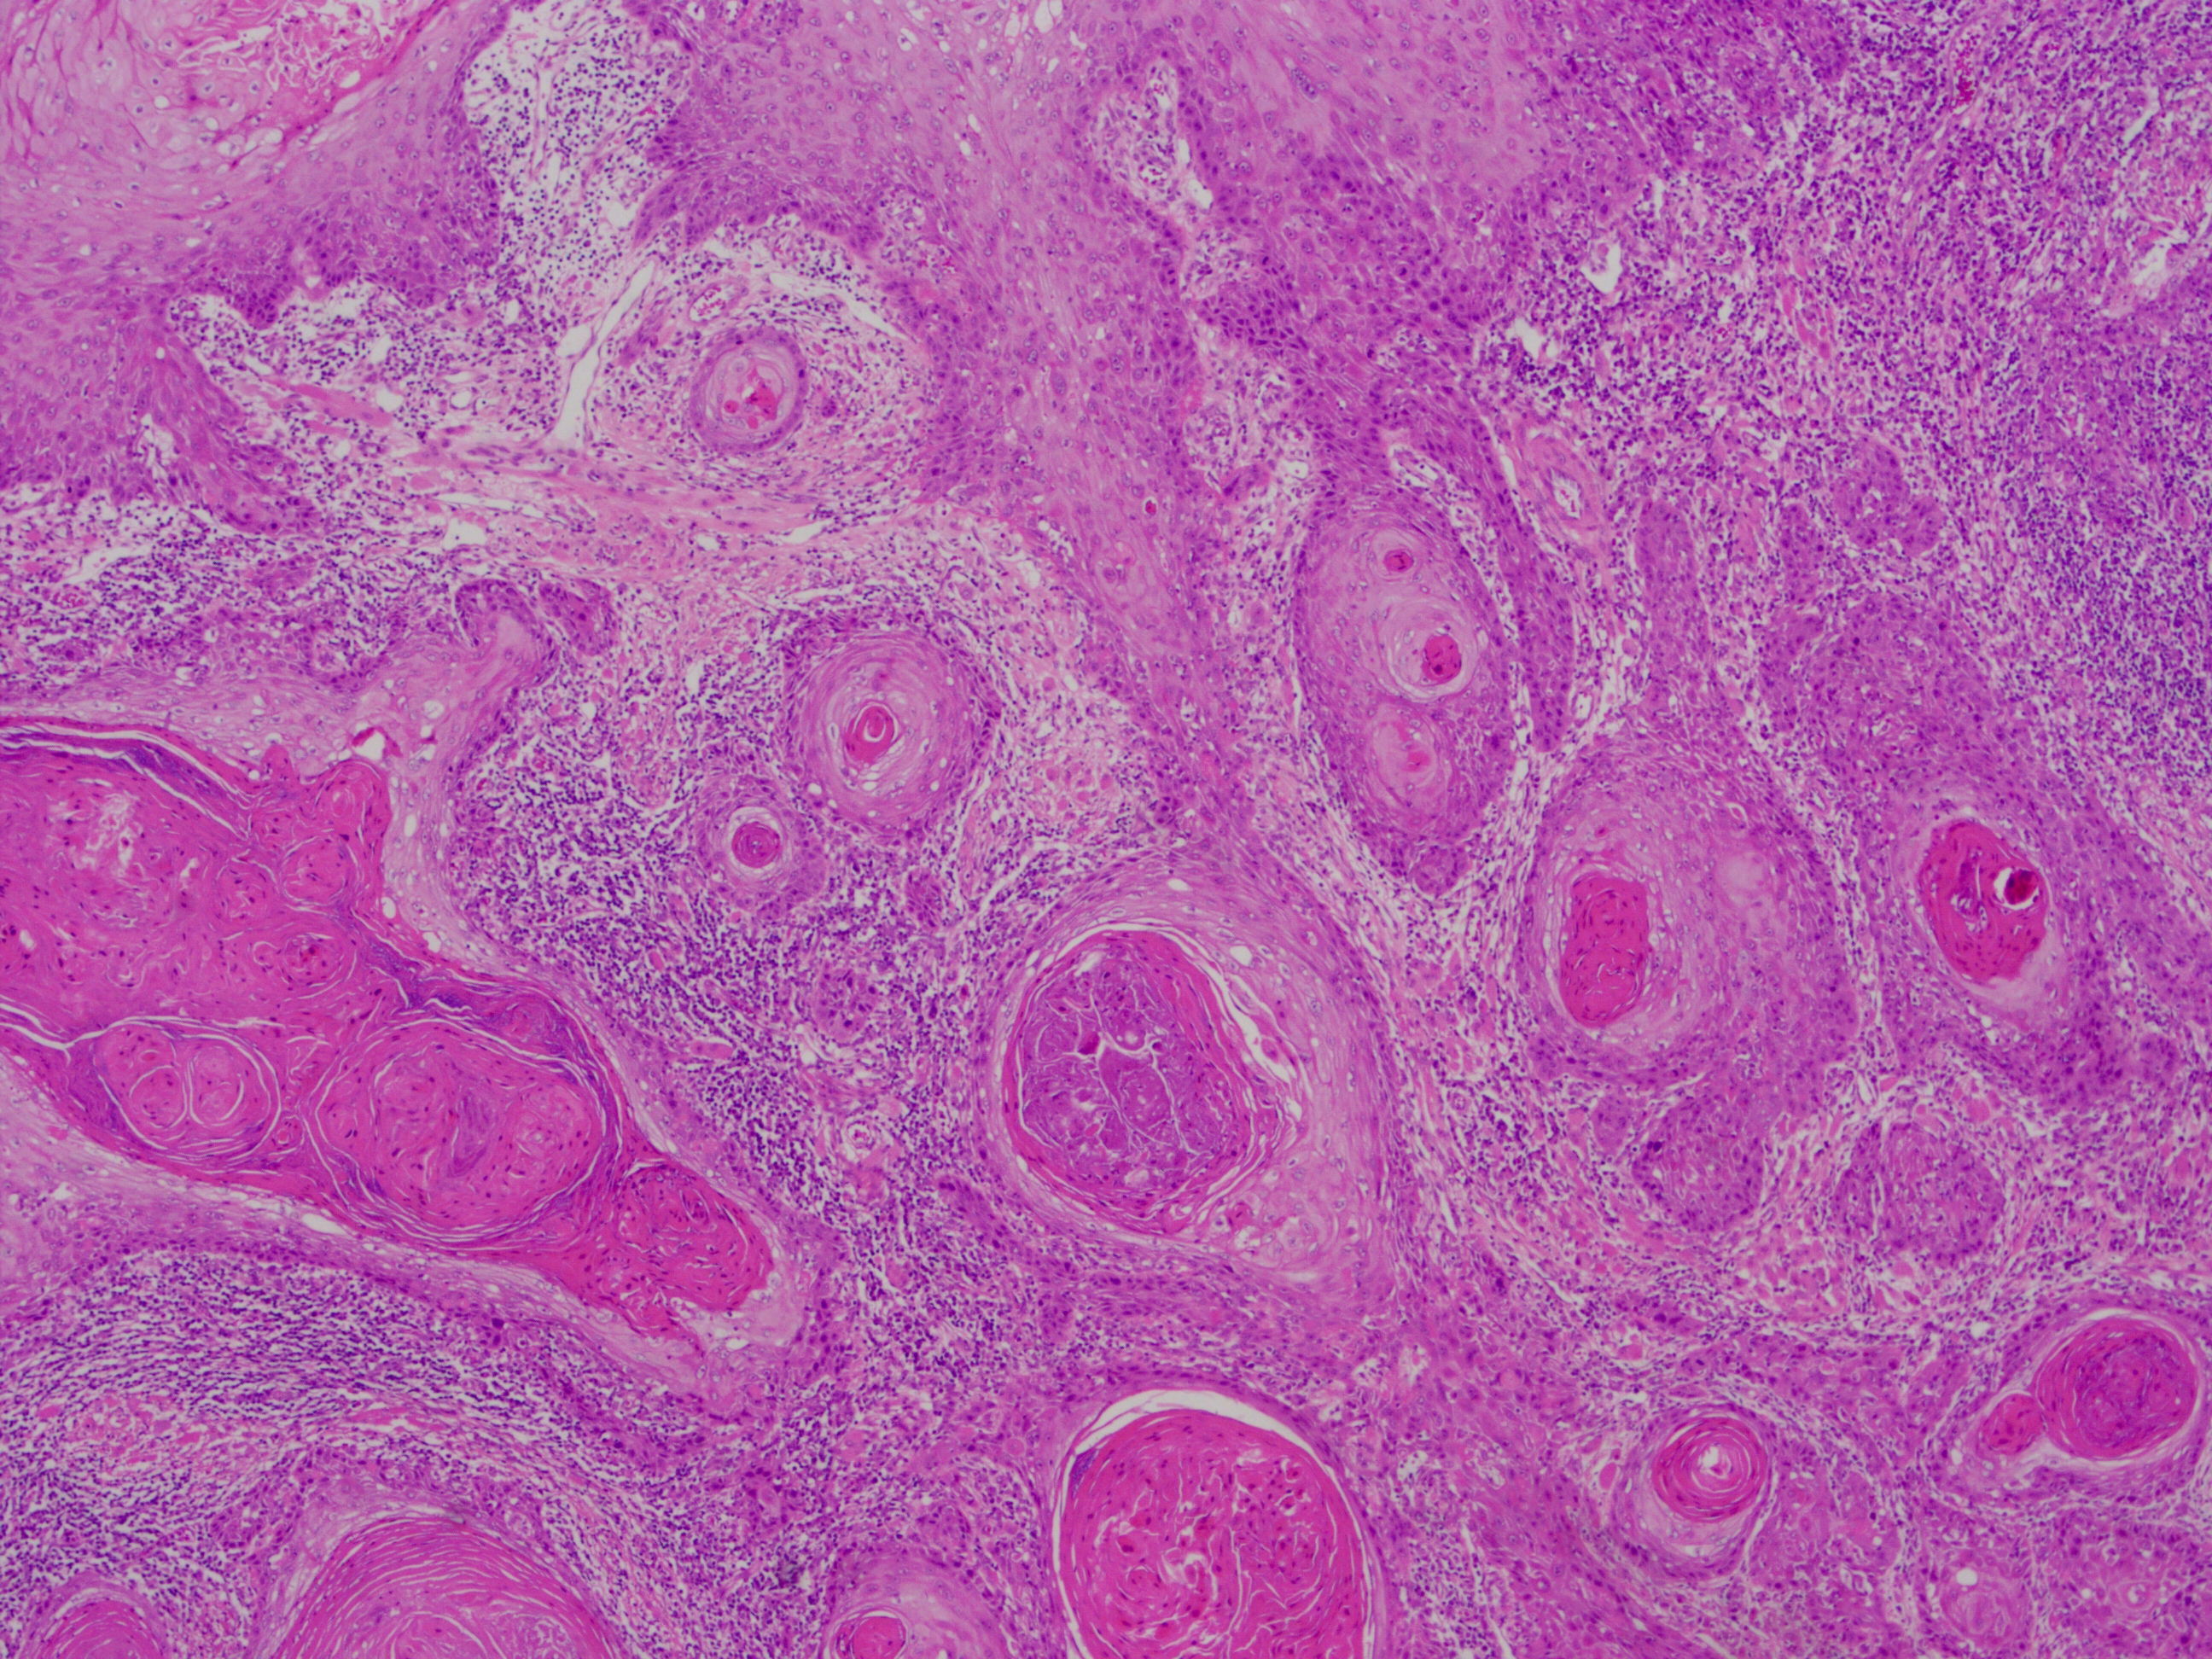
Image 1: H&E stain, original magnification ×40.
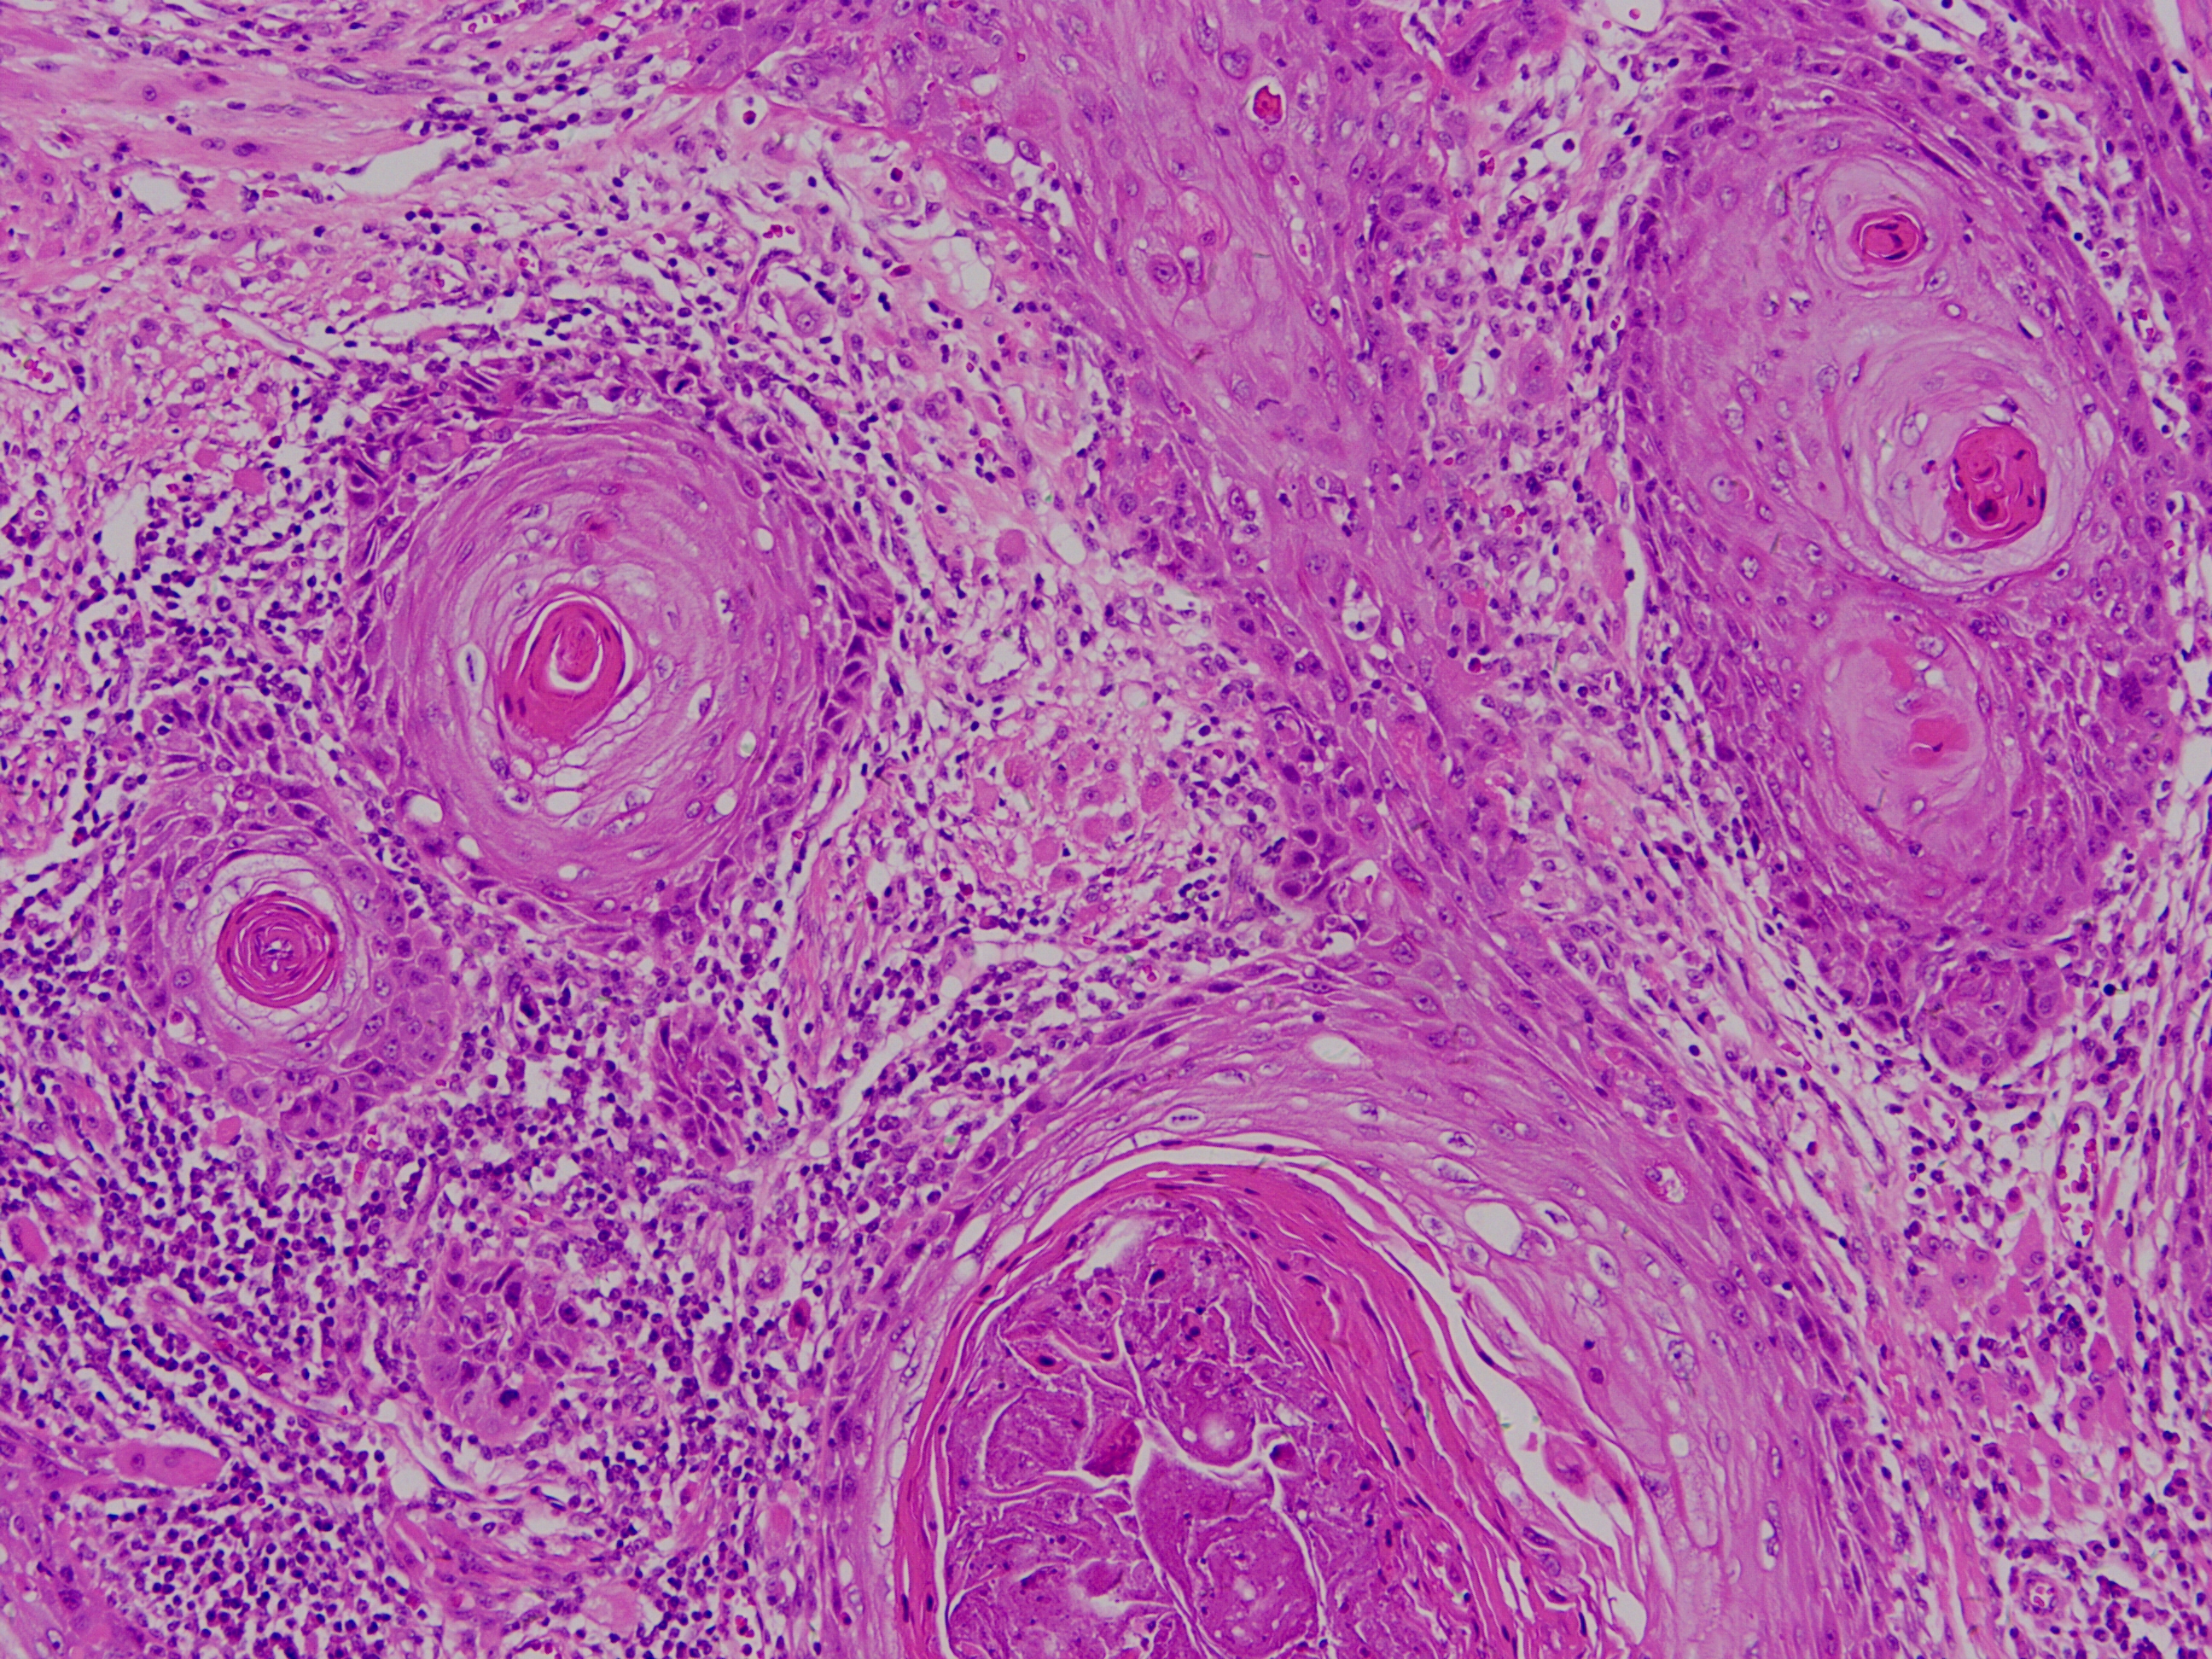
Image 2: H&E stain, original magnification ×100.
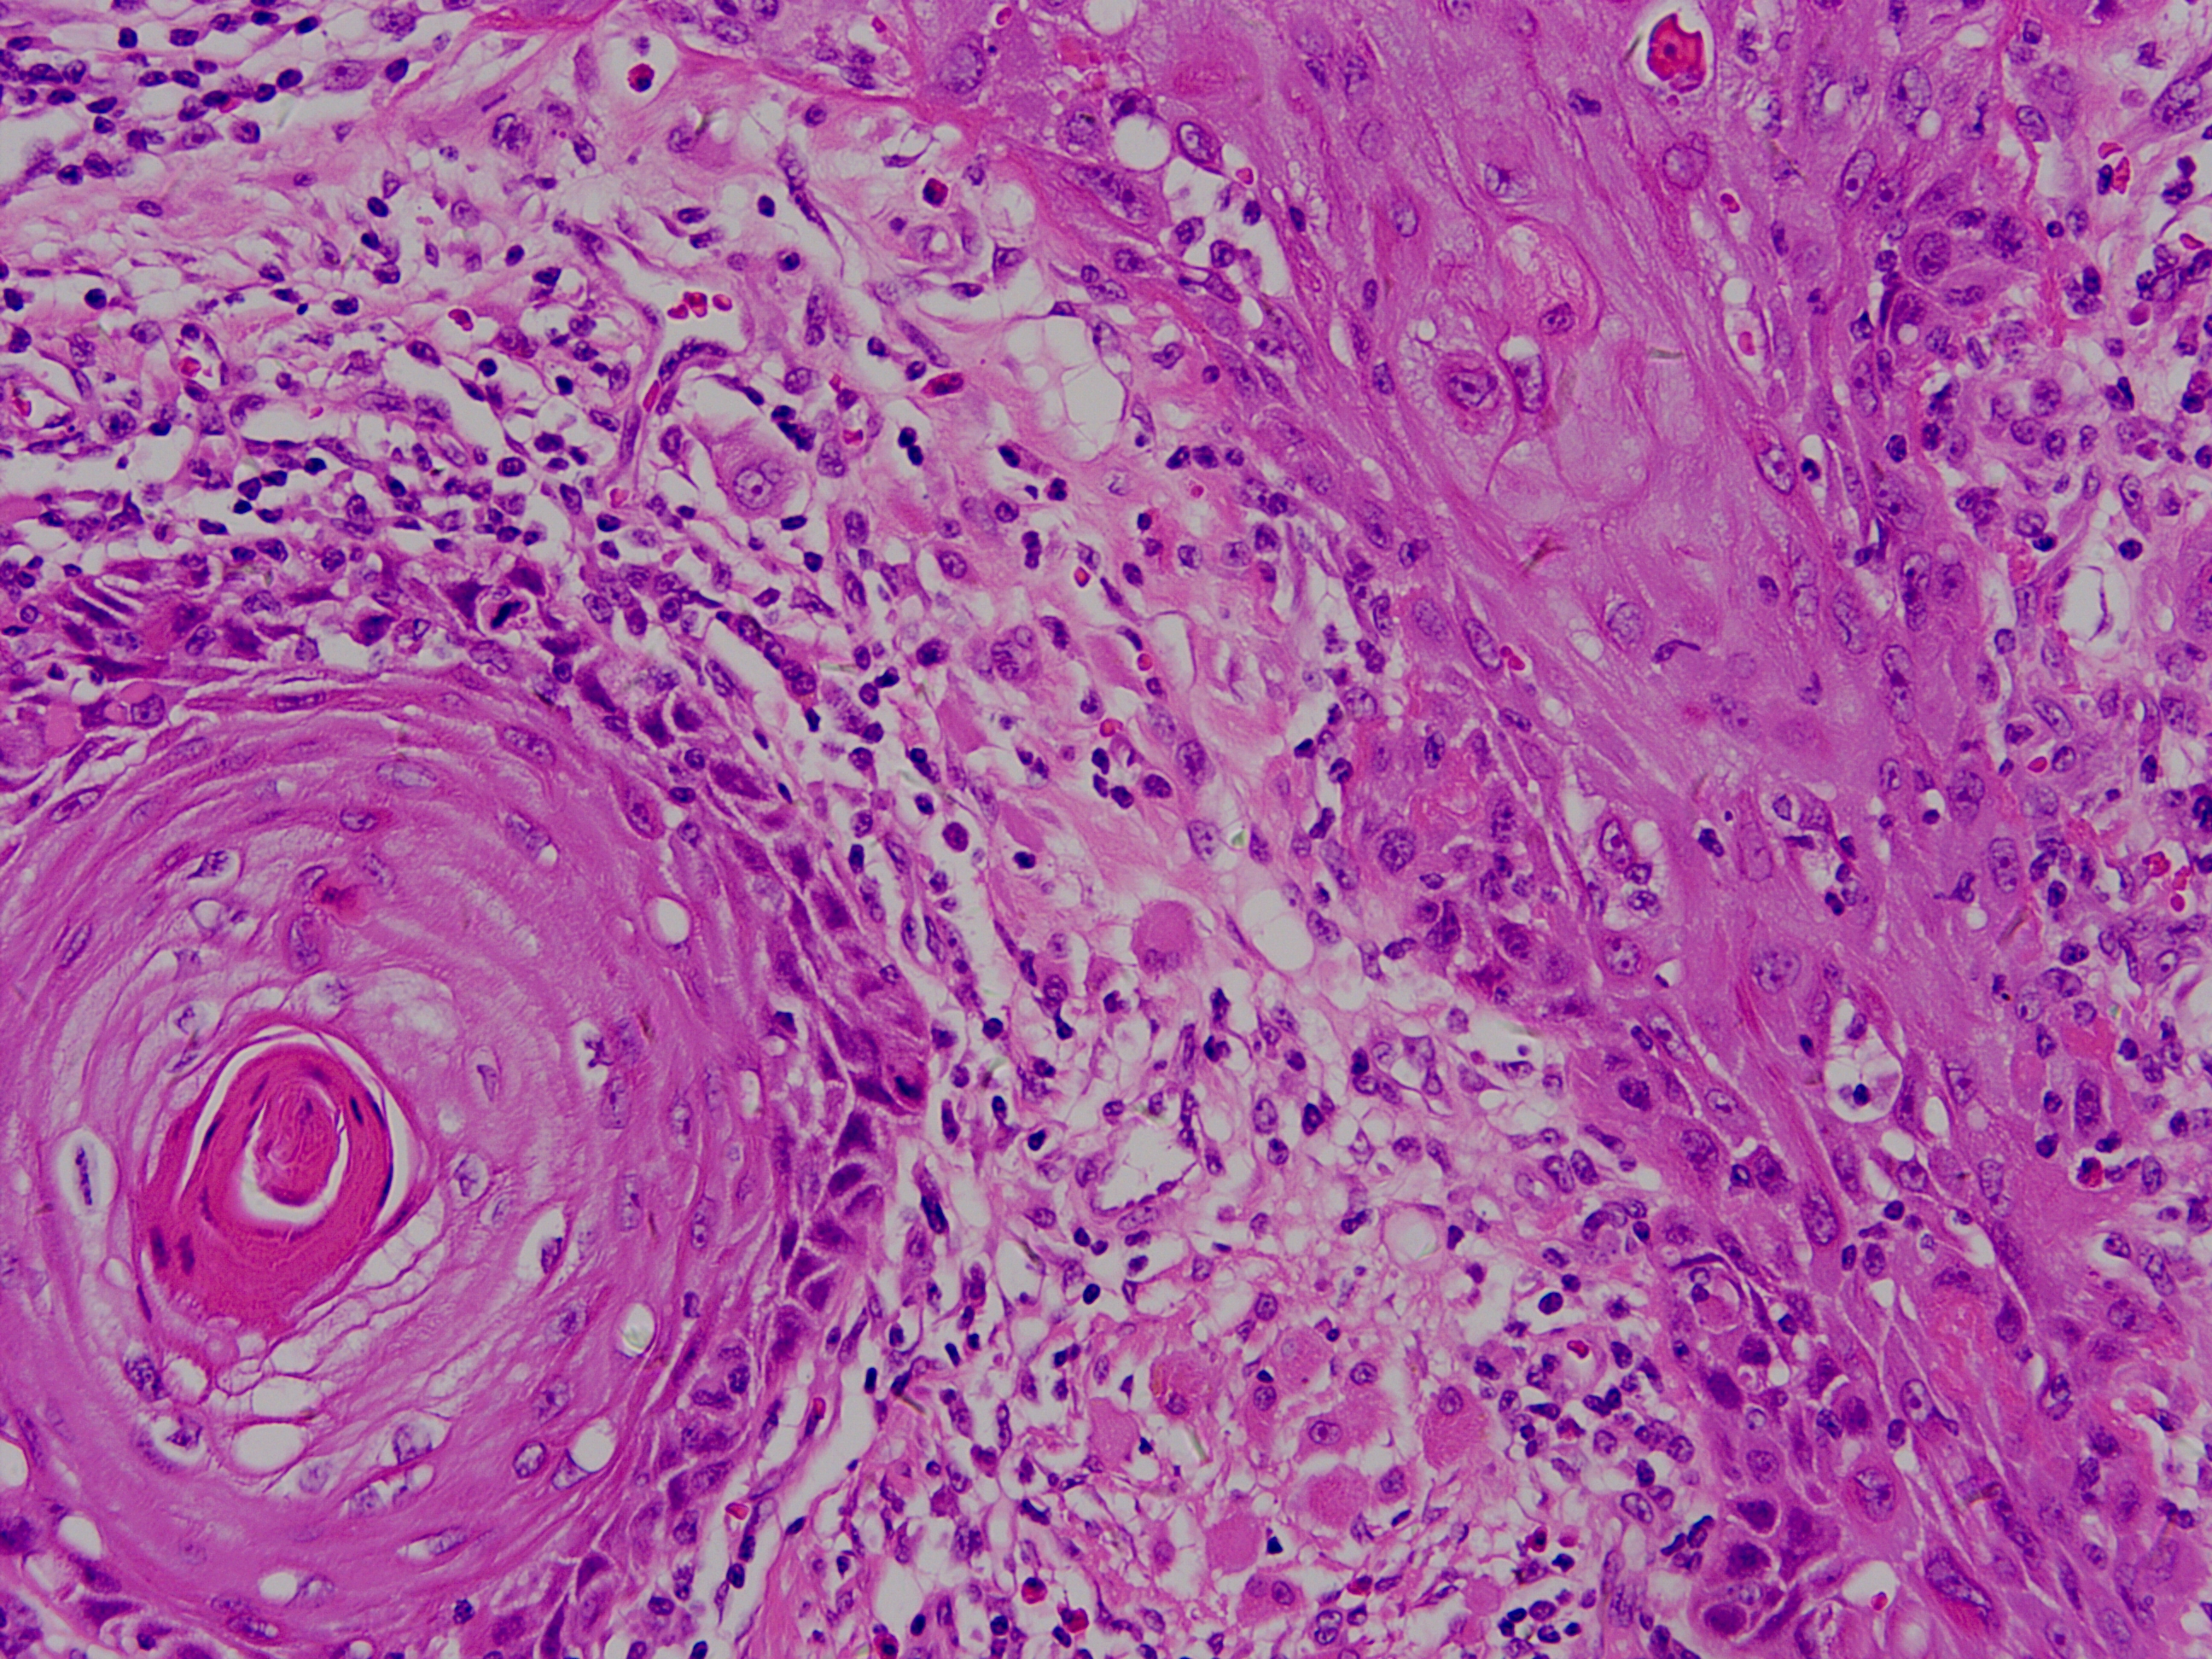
Image 3: H&E stain, original magnification ×200.
H&E section from the tongue showing the tumor core.
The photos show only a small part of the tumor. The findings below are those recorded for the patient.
Pathology gave a diagnosis of moderately differentiated squamous cell carcinoma (G2). There is no record of perineural invasion (PNI), intravascular tumor emboli or metastasis to head and neck lymph nodes. The surgical margin was recorded as negative.